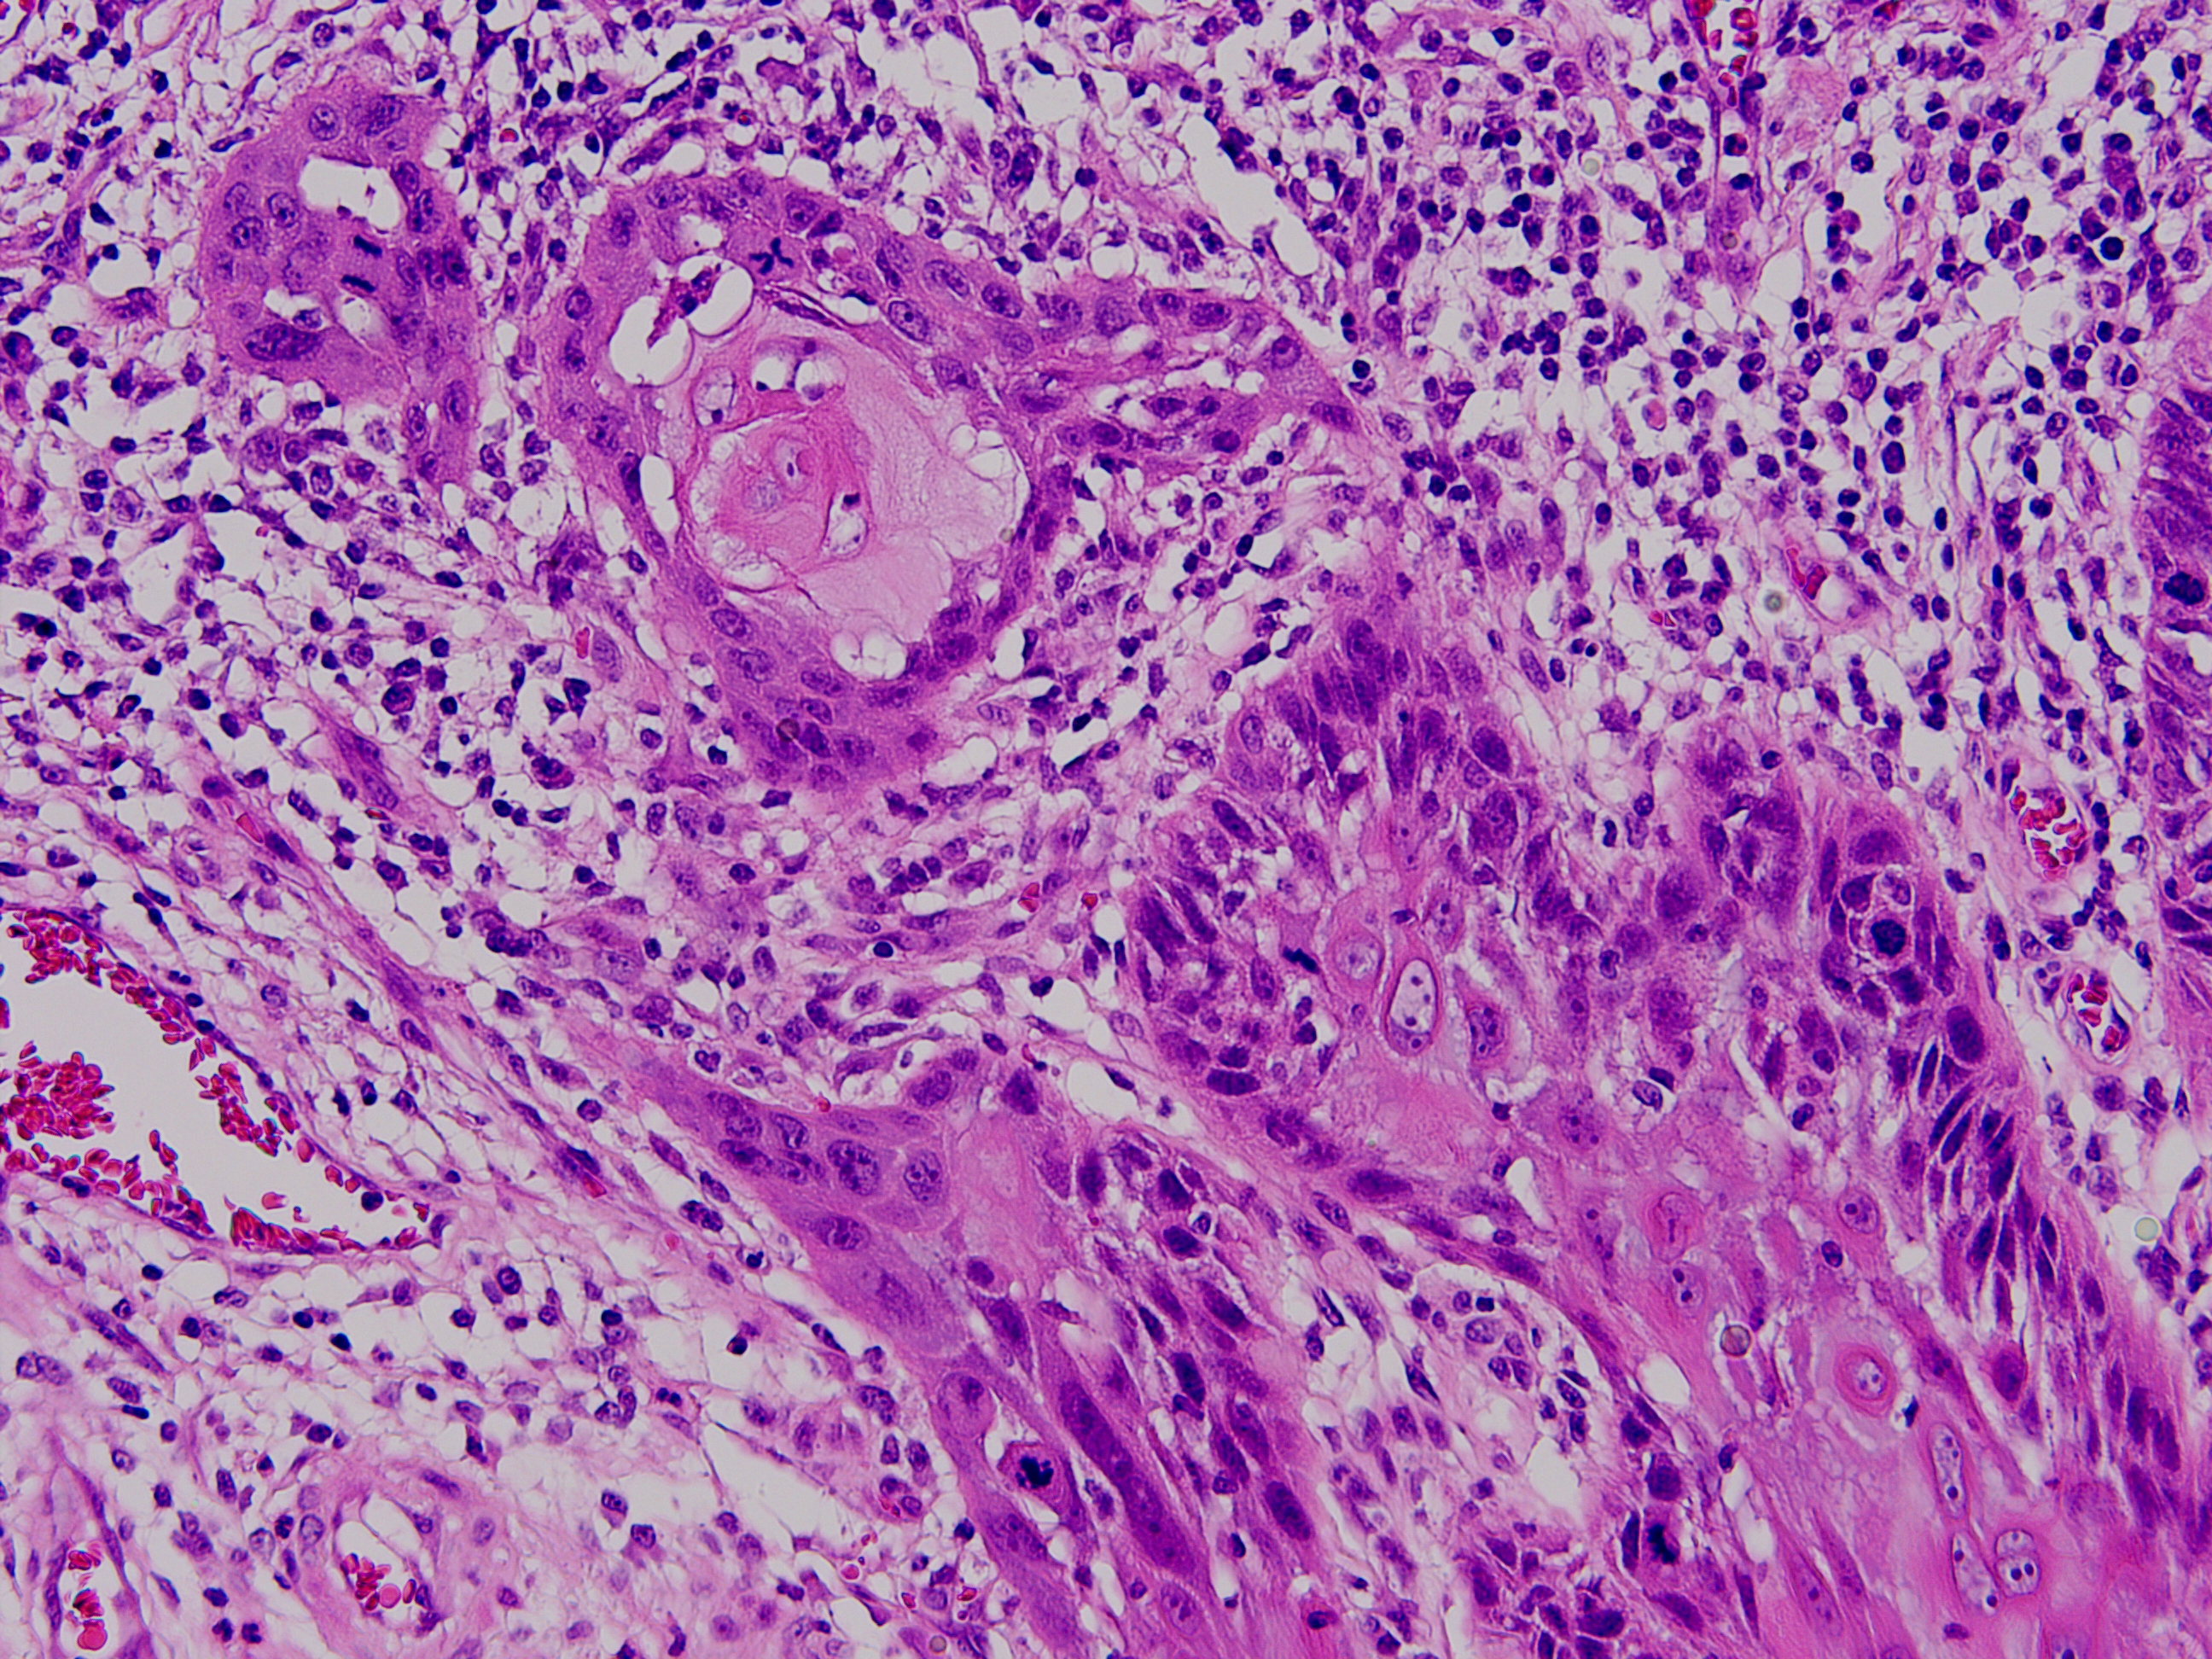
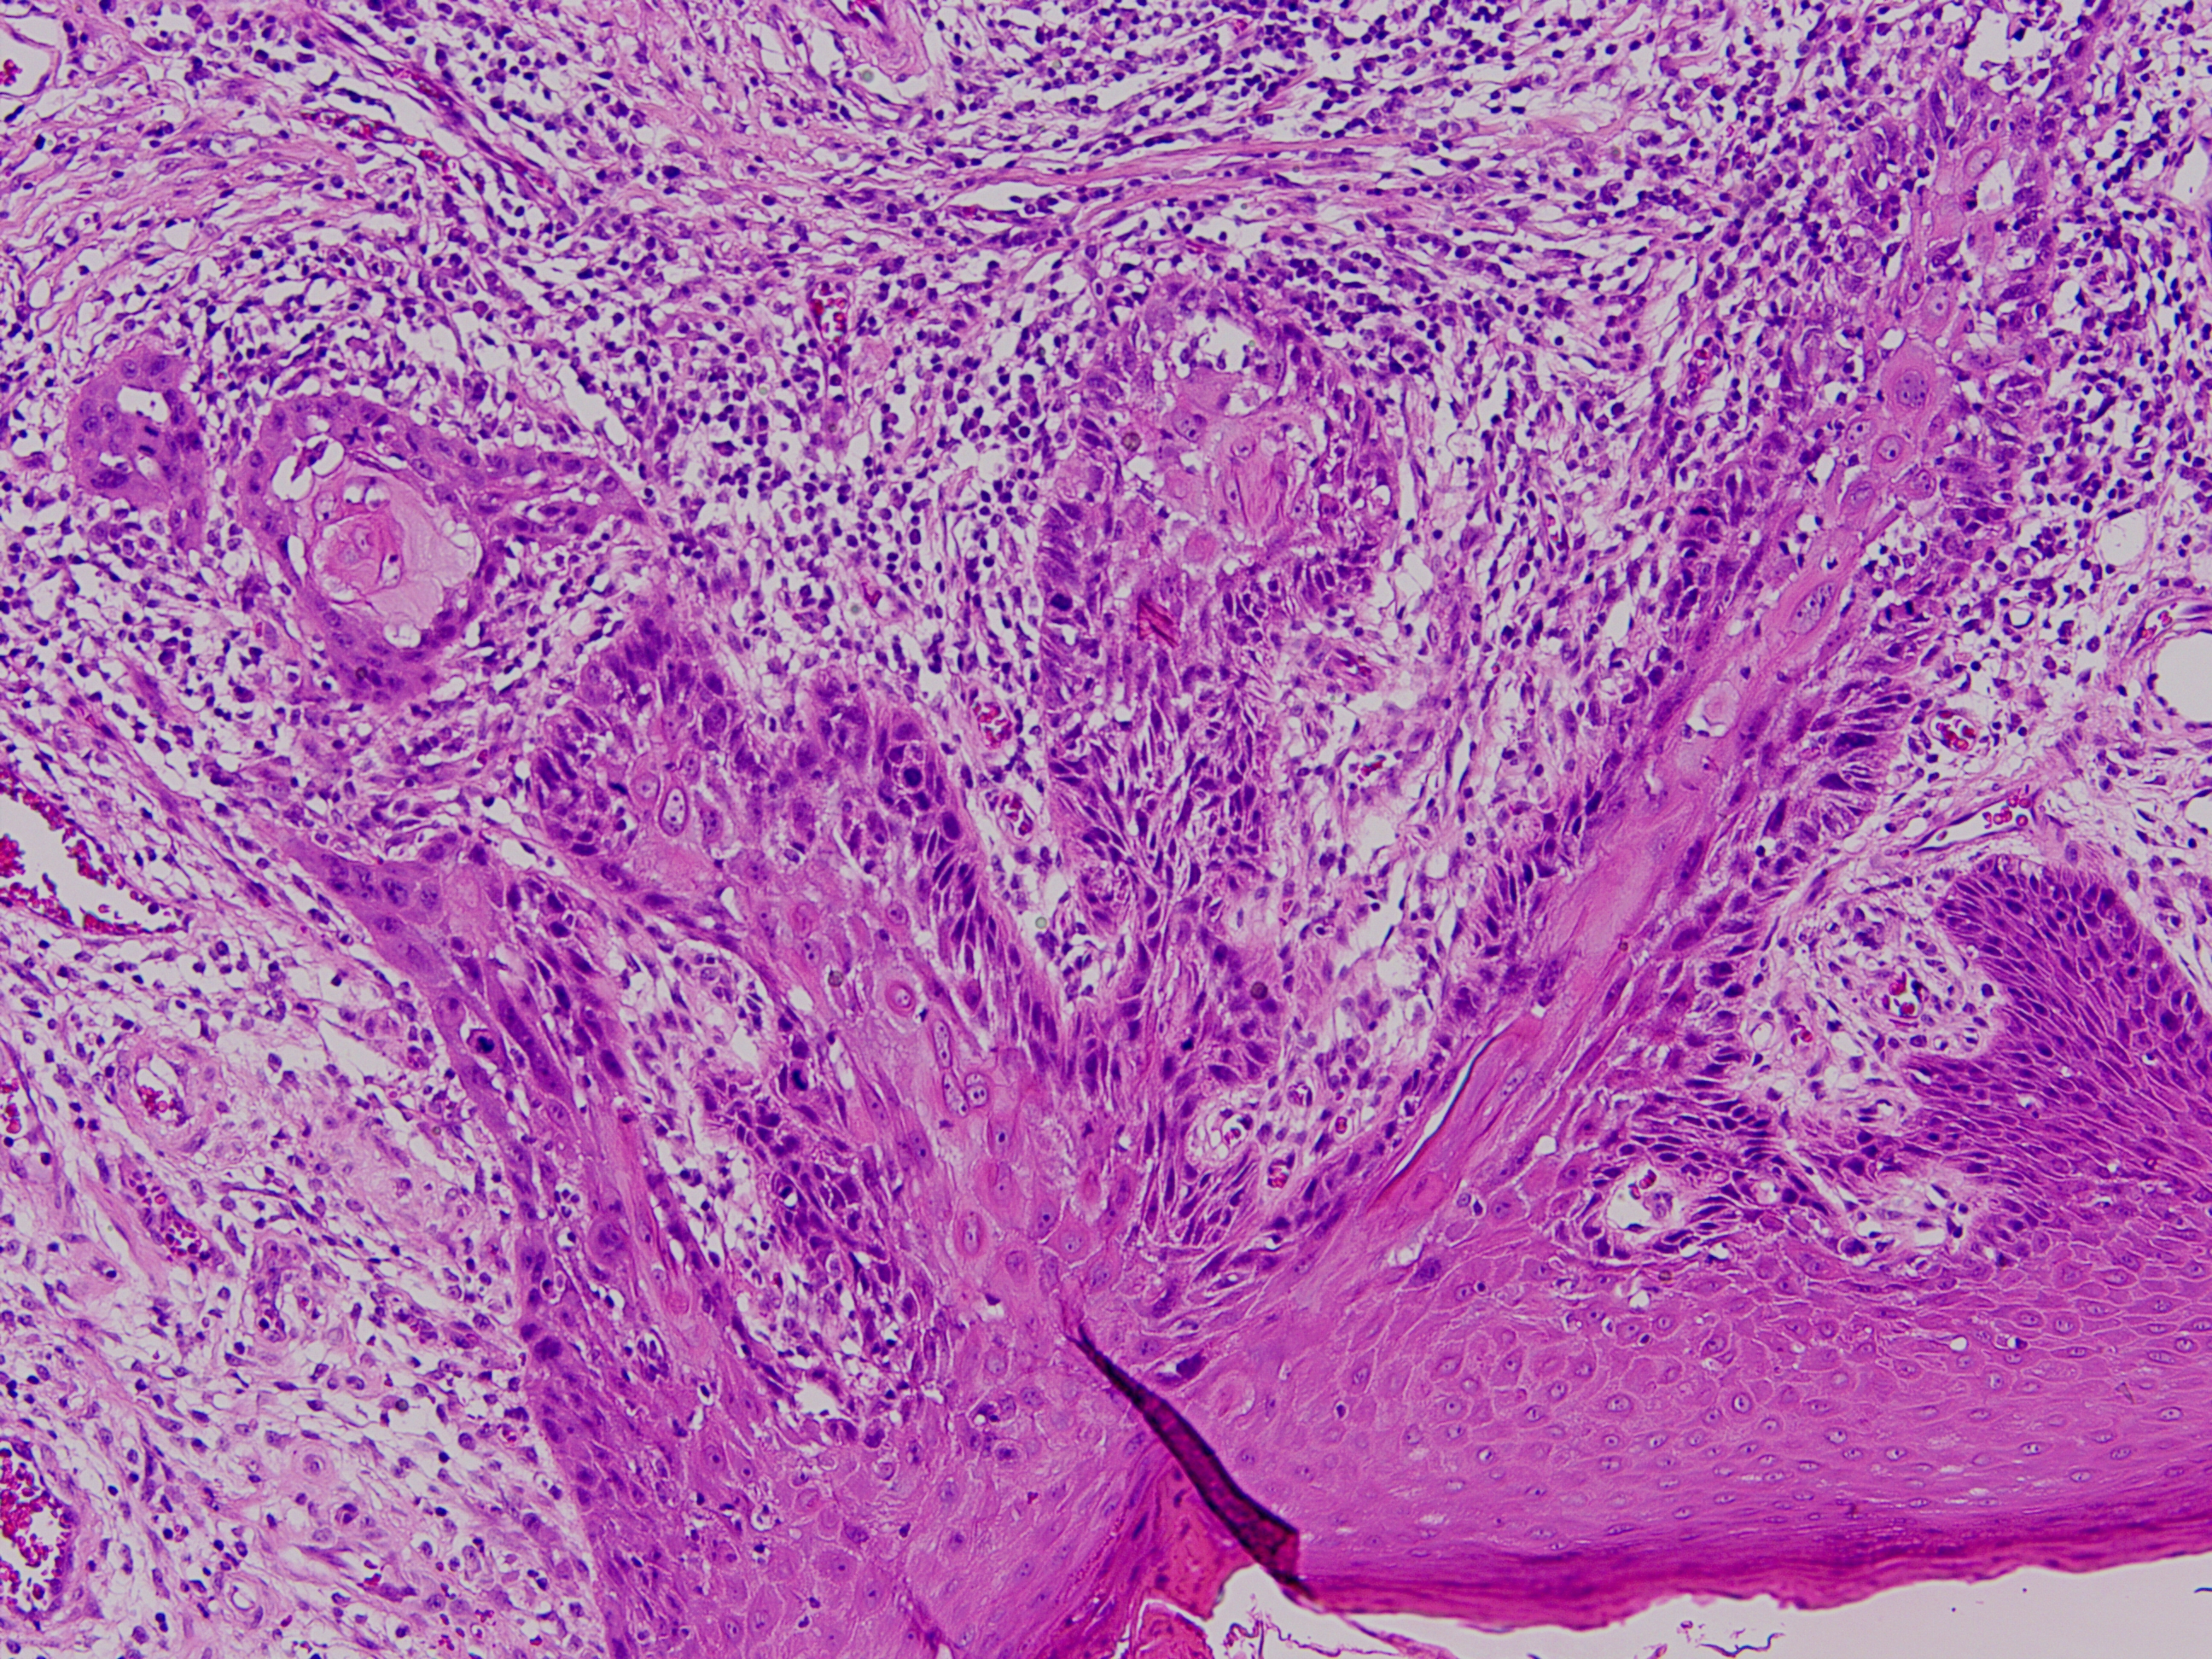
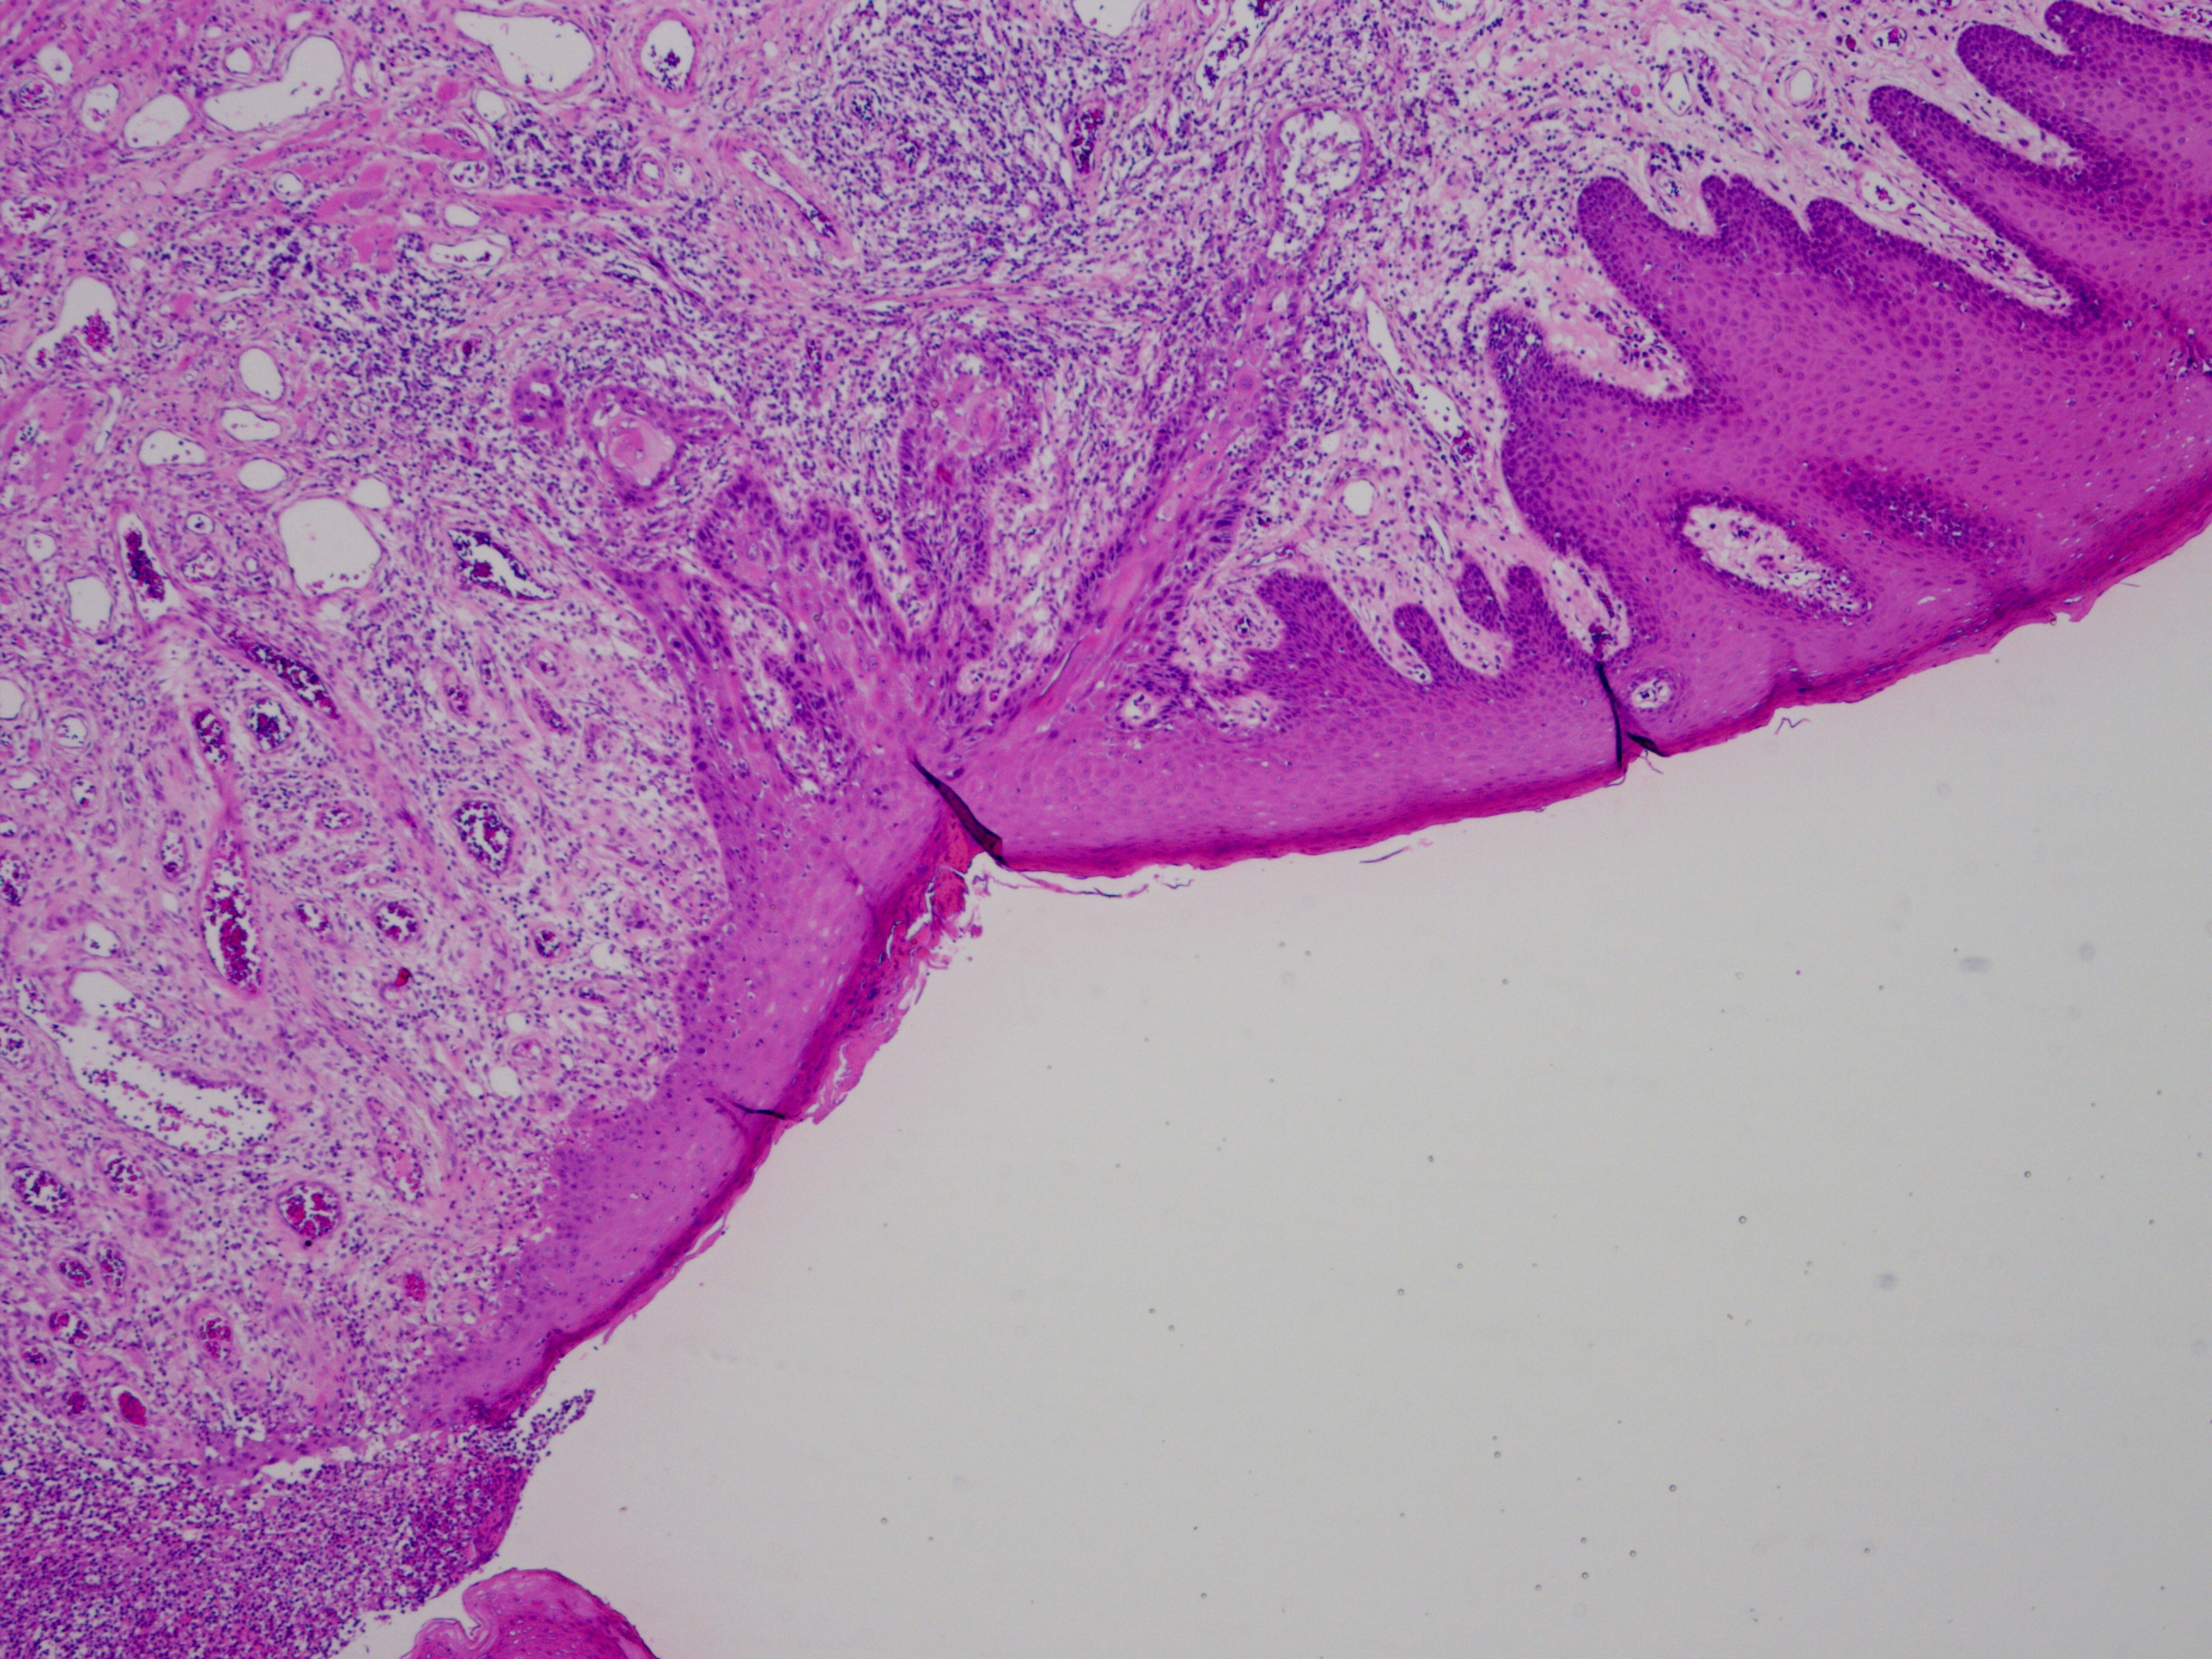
H&E section from the tongue showing the tumor at ×200, ×100 and ×40, in that order.
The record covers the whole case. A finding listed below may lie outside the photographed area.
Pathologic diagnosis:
Squamous cell carcinoma (SCC), moderately differentiated.
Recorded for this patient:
The record shows no intravascular tumor emboli, perineural invasion (PNI) or metastasis to head and neck lymph nodes. The surgical margin was recorded as clear of tumor.